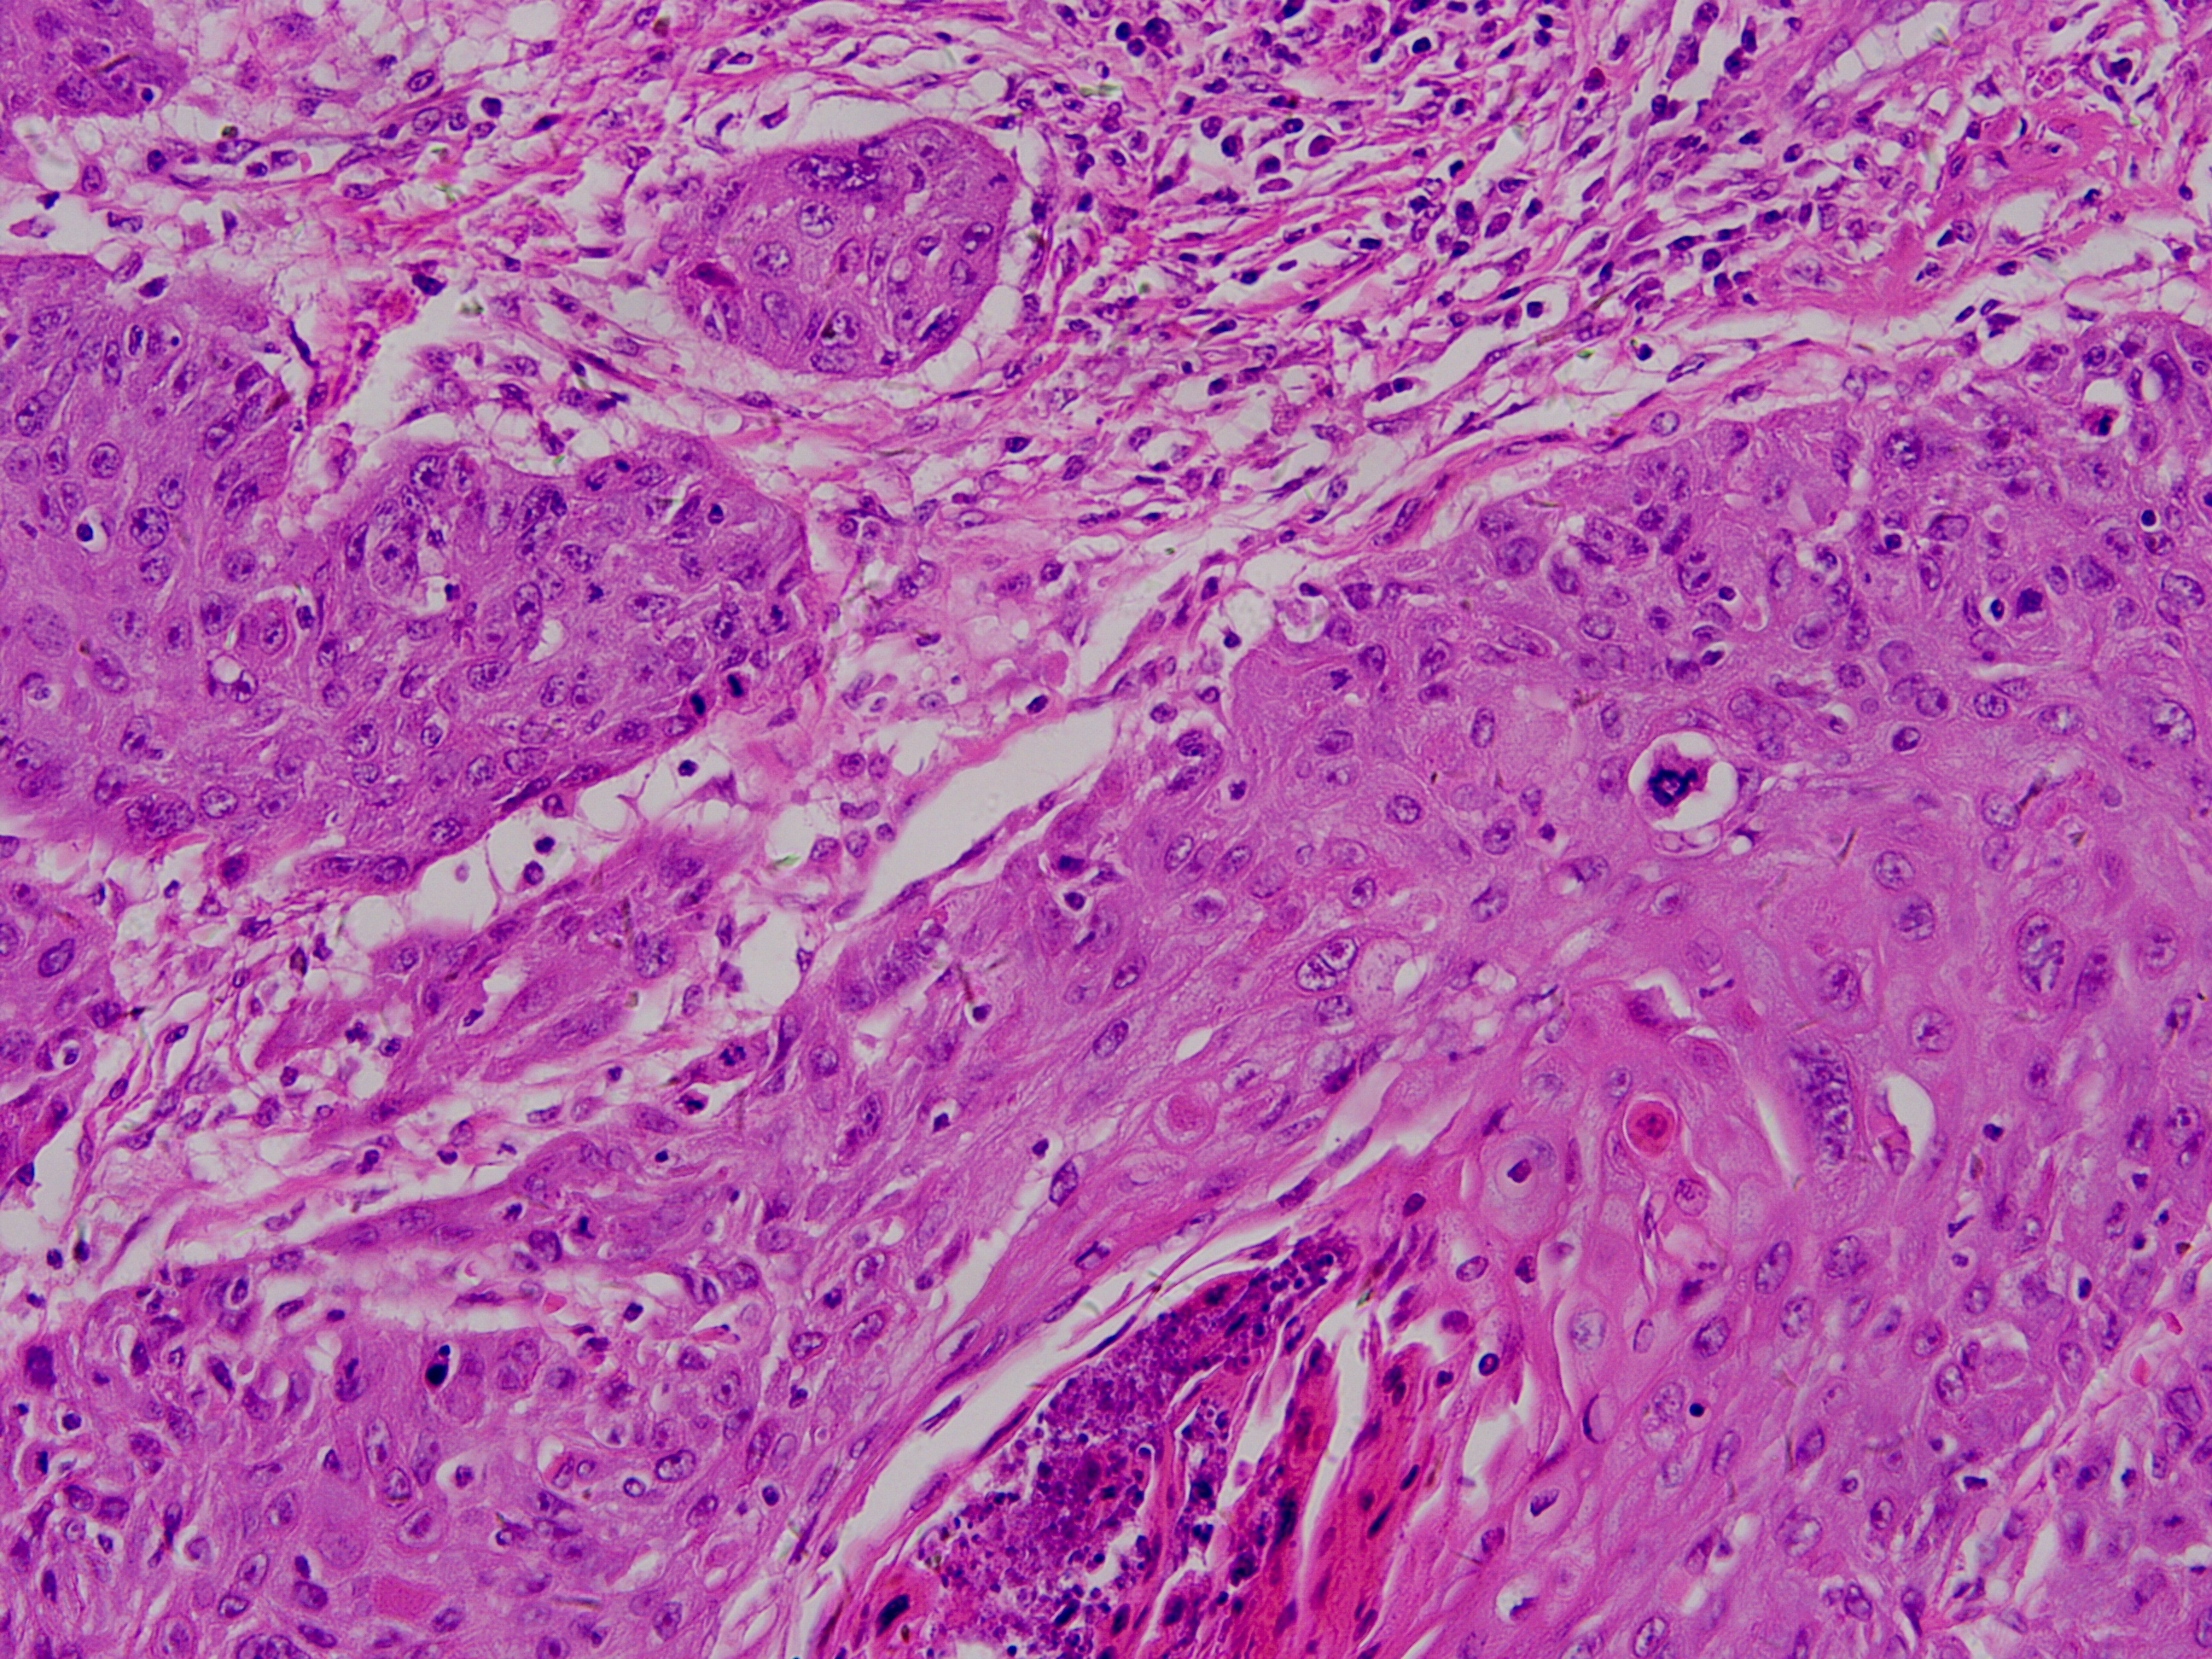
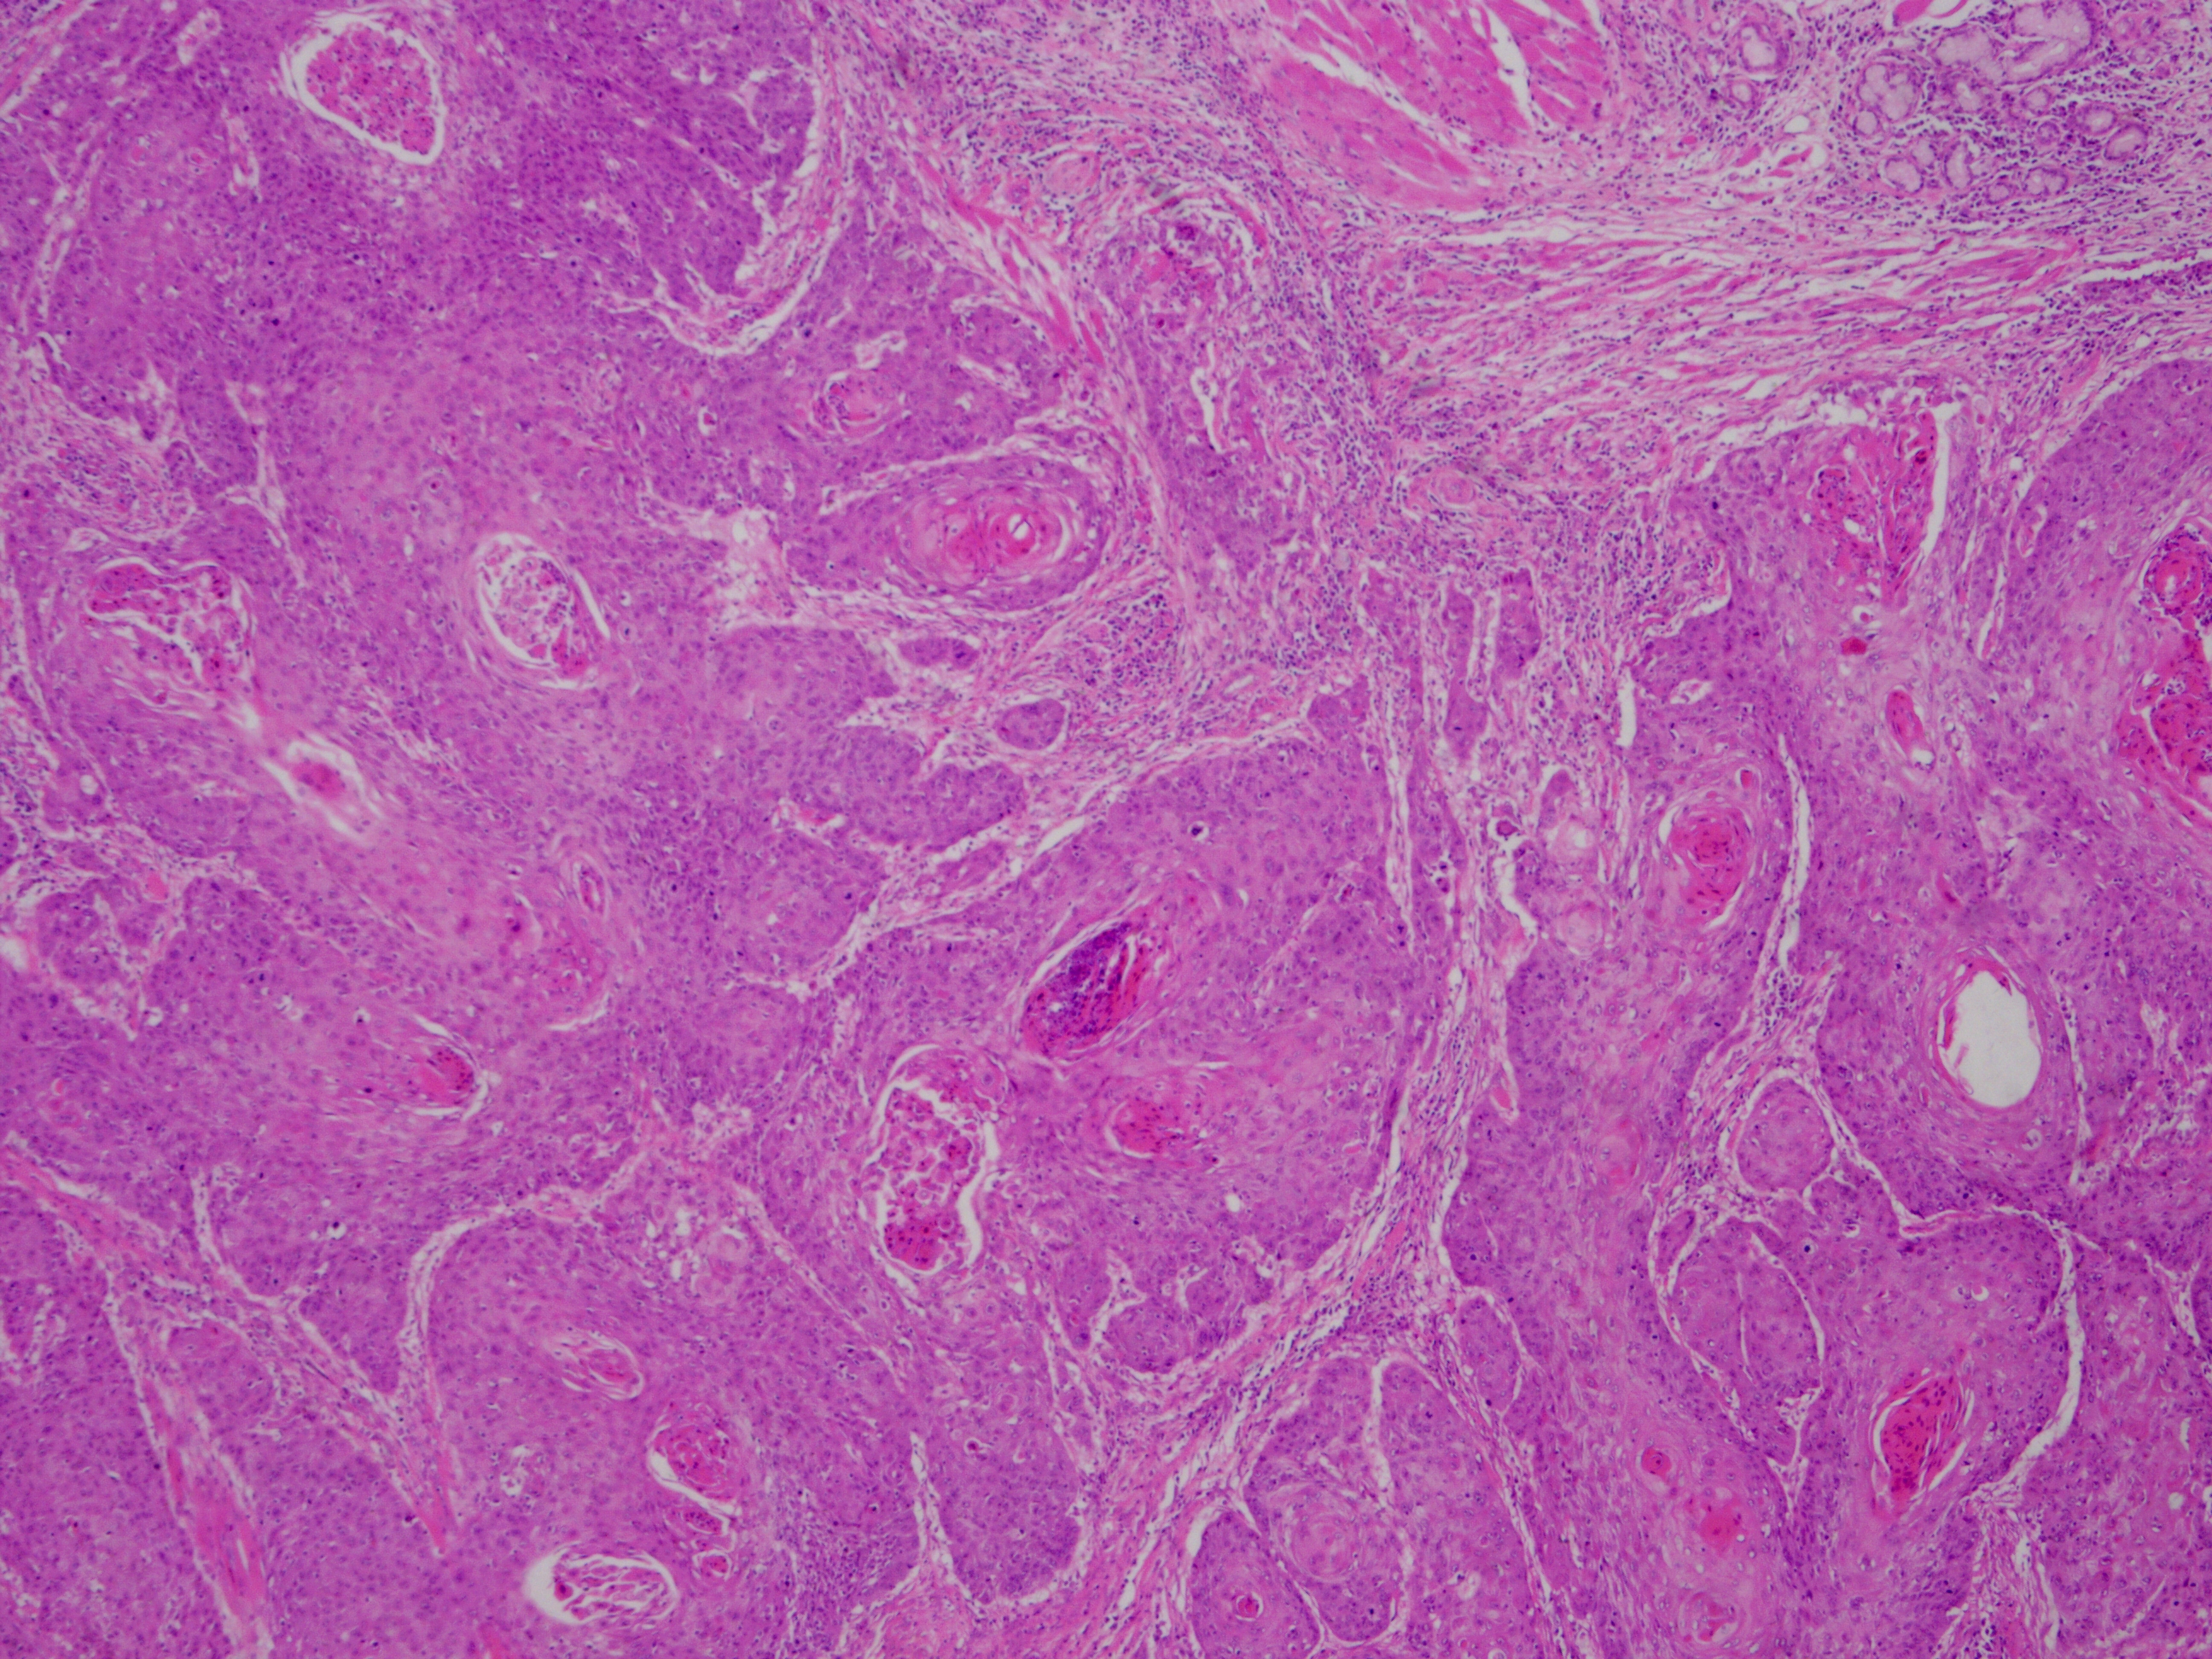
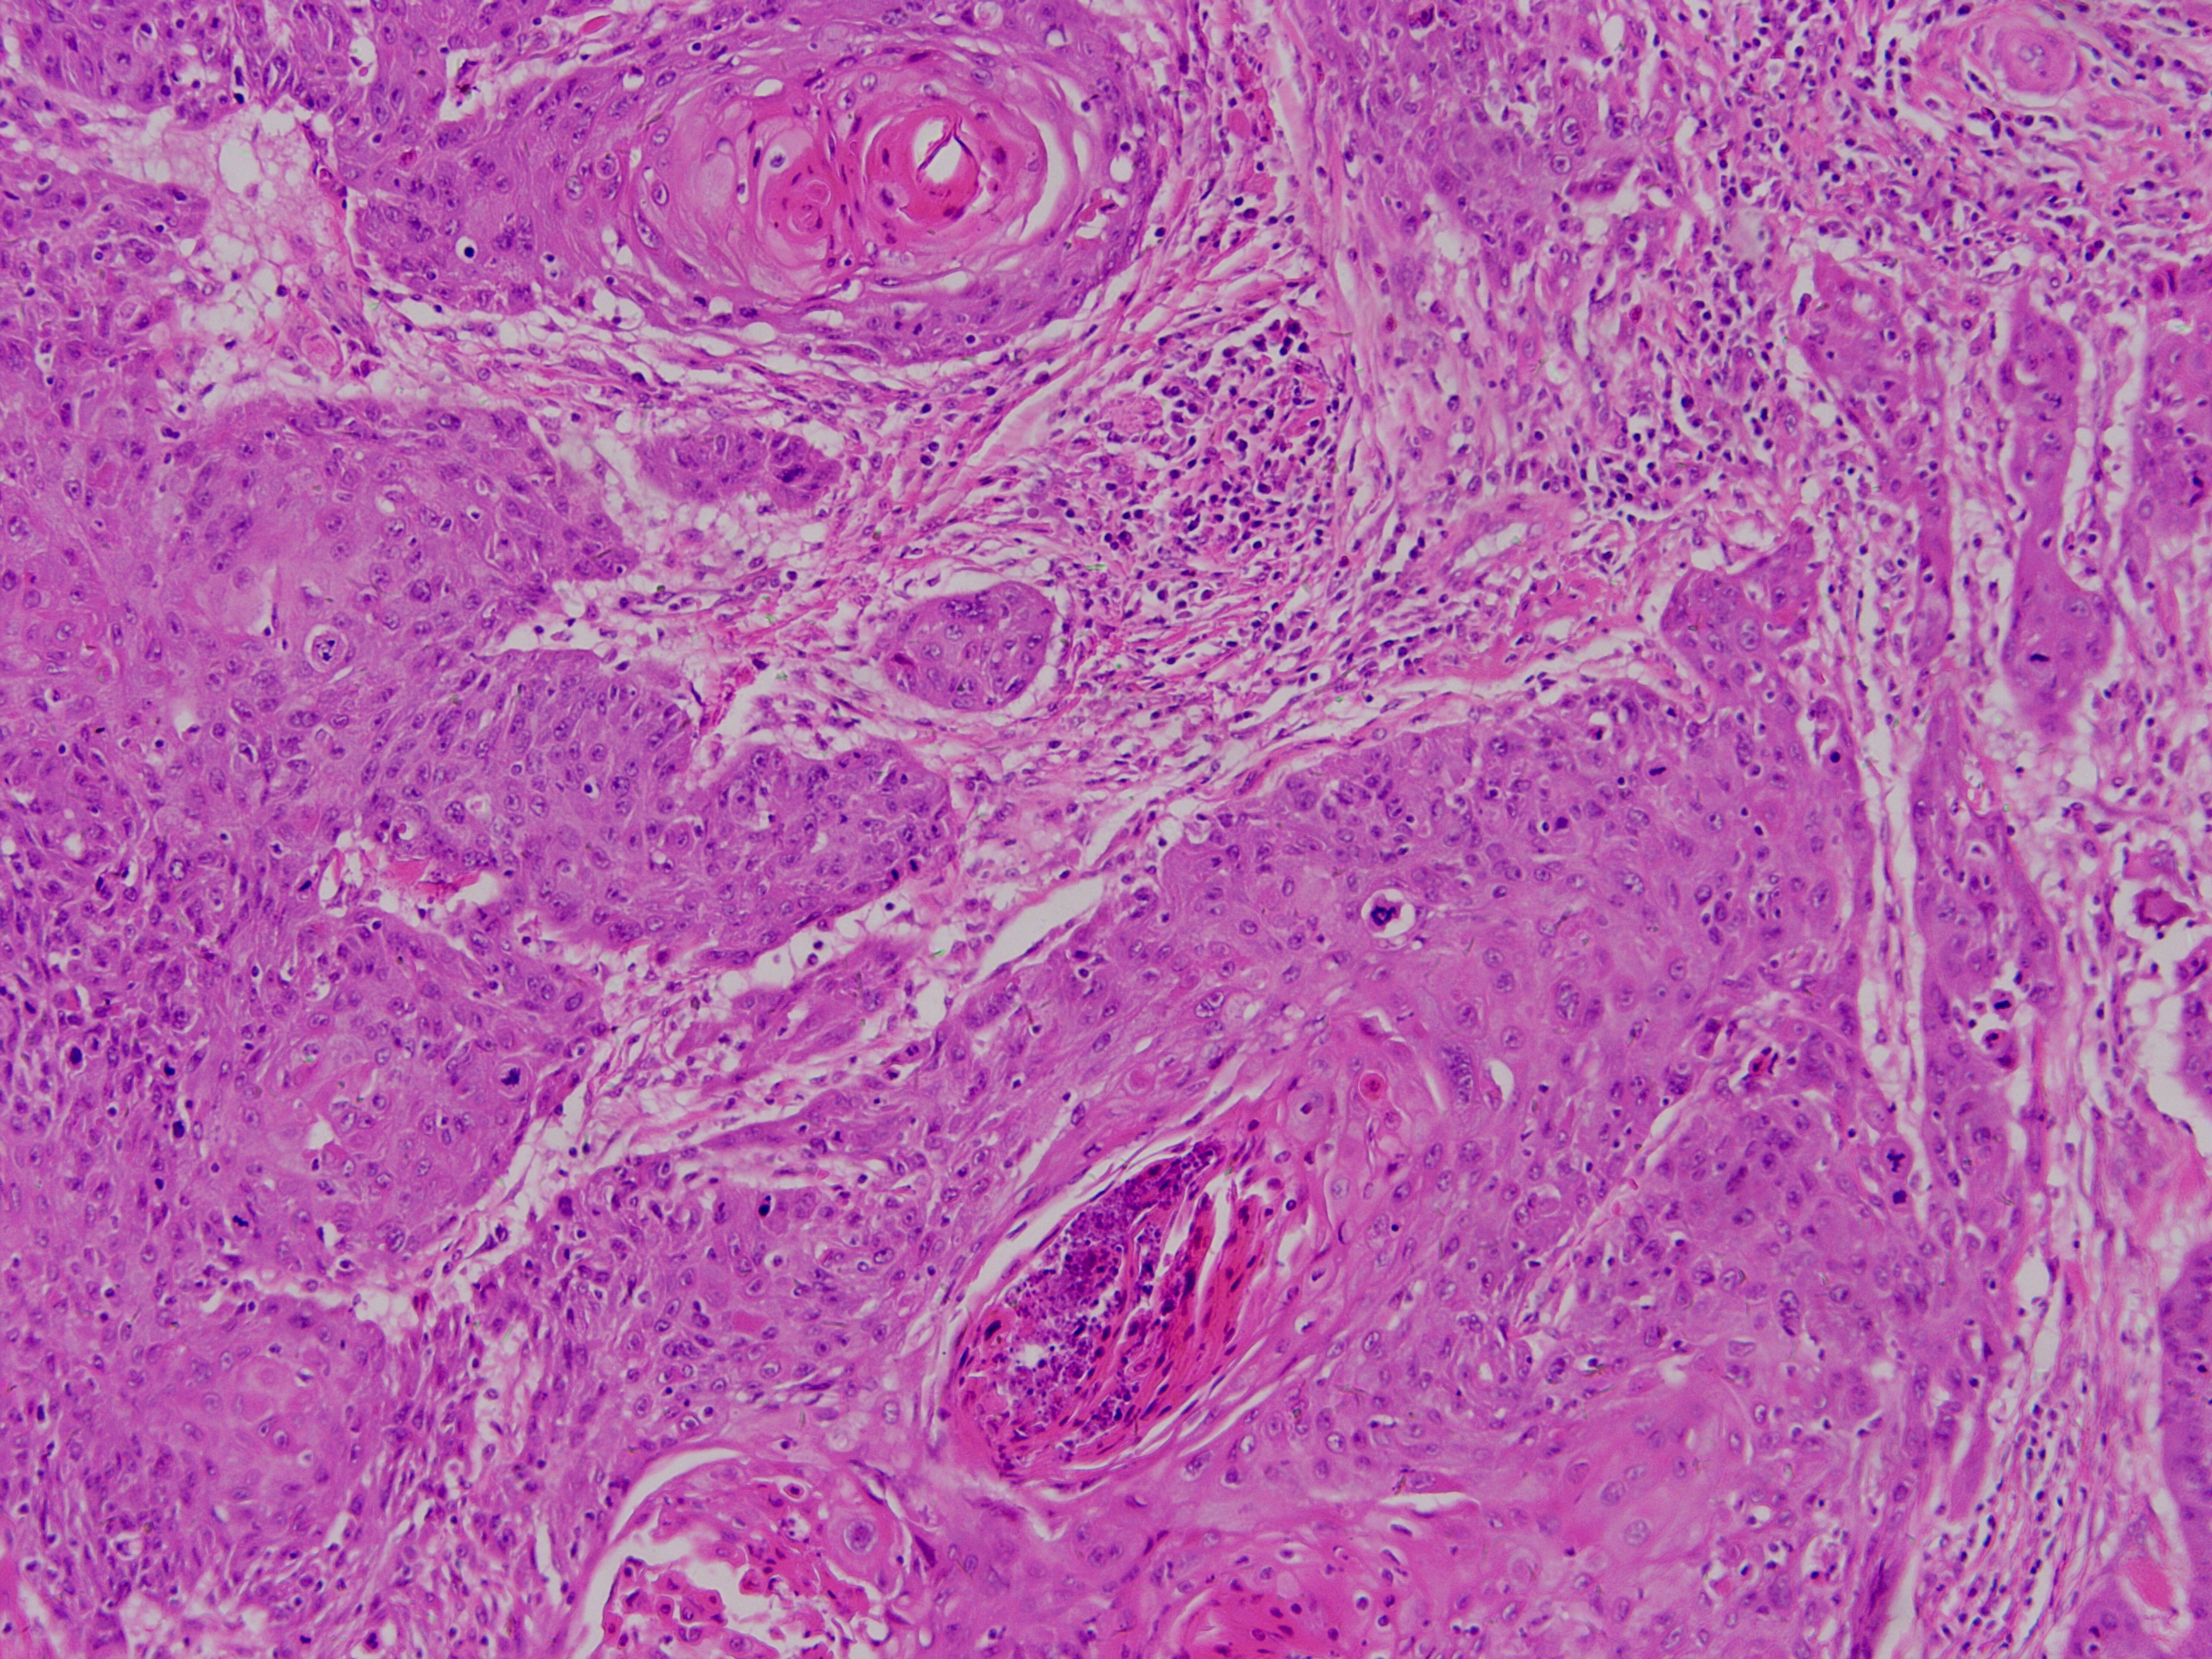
H&E-stained tissue from a patient who had surgery for a lesion of the tongue. The photos show the central part of the tumor at original magnifications of x200, x40 and x100, in that order.
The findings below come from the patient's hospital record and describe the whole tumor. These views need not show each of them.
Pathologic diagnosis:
Moderately differentiated squamous cell carcinoma (G2).
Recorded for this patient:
The record also documents vascular invasion. No evidence of perineural invasion or regional lymph node metastasis is recorded. The resection margin was recorded as clear of tumor.